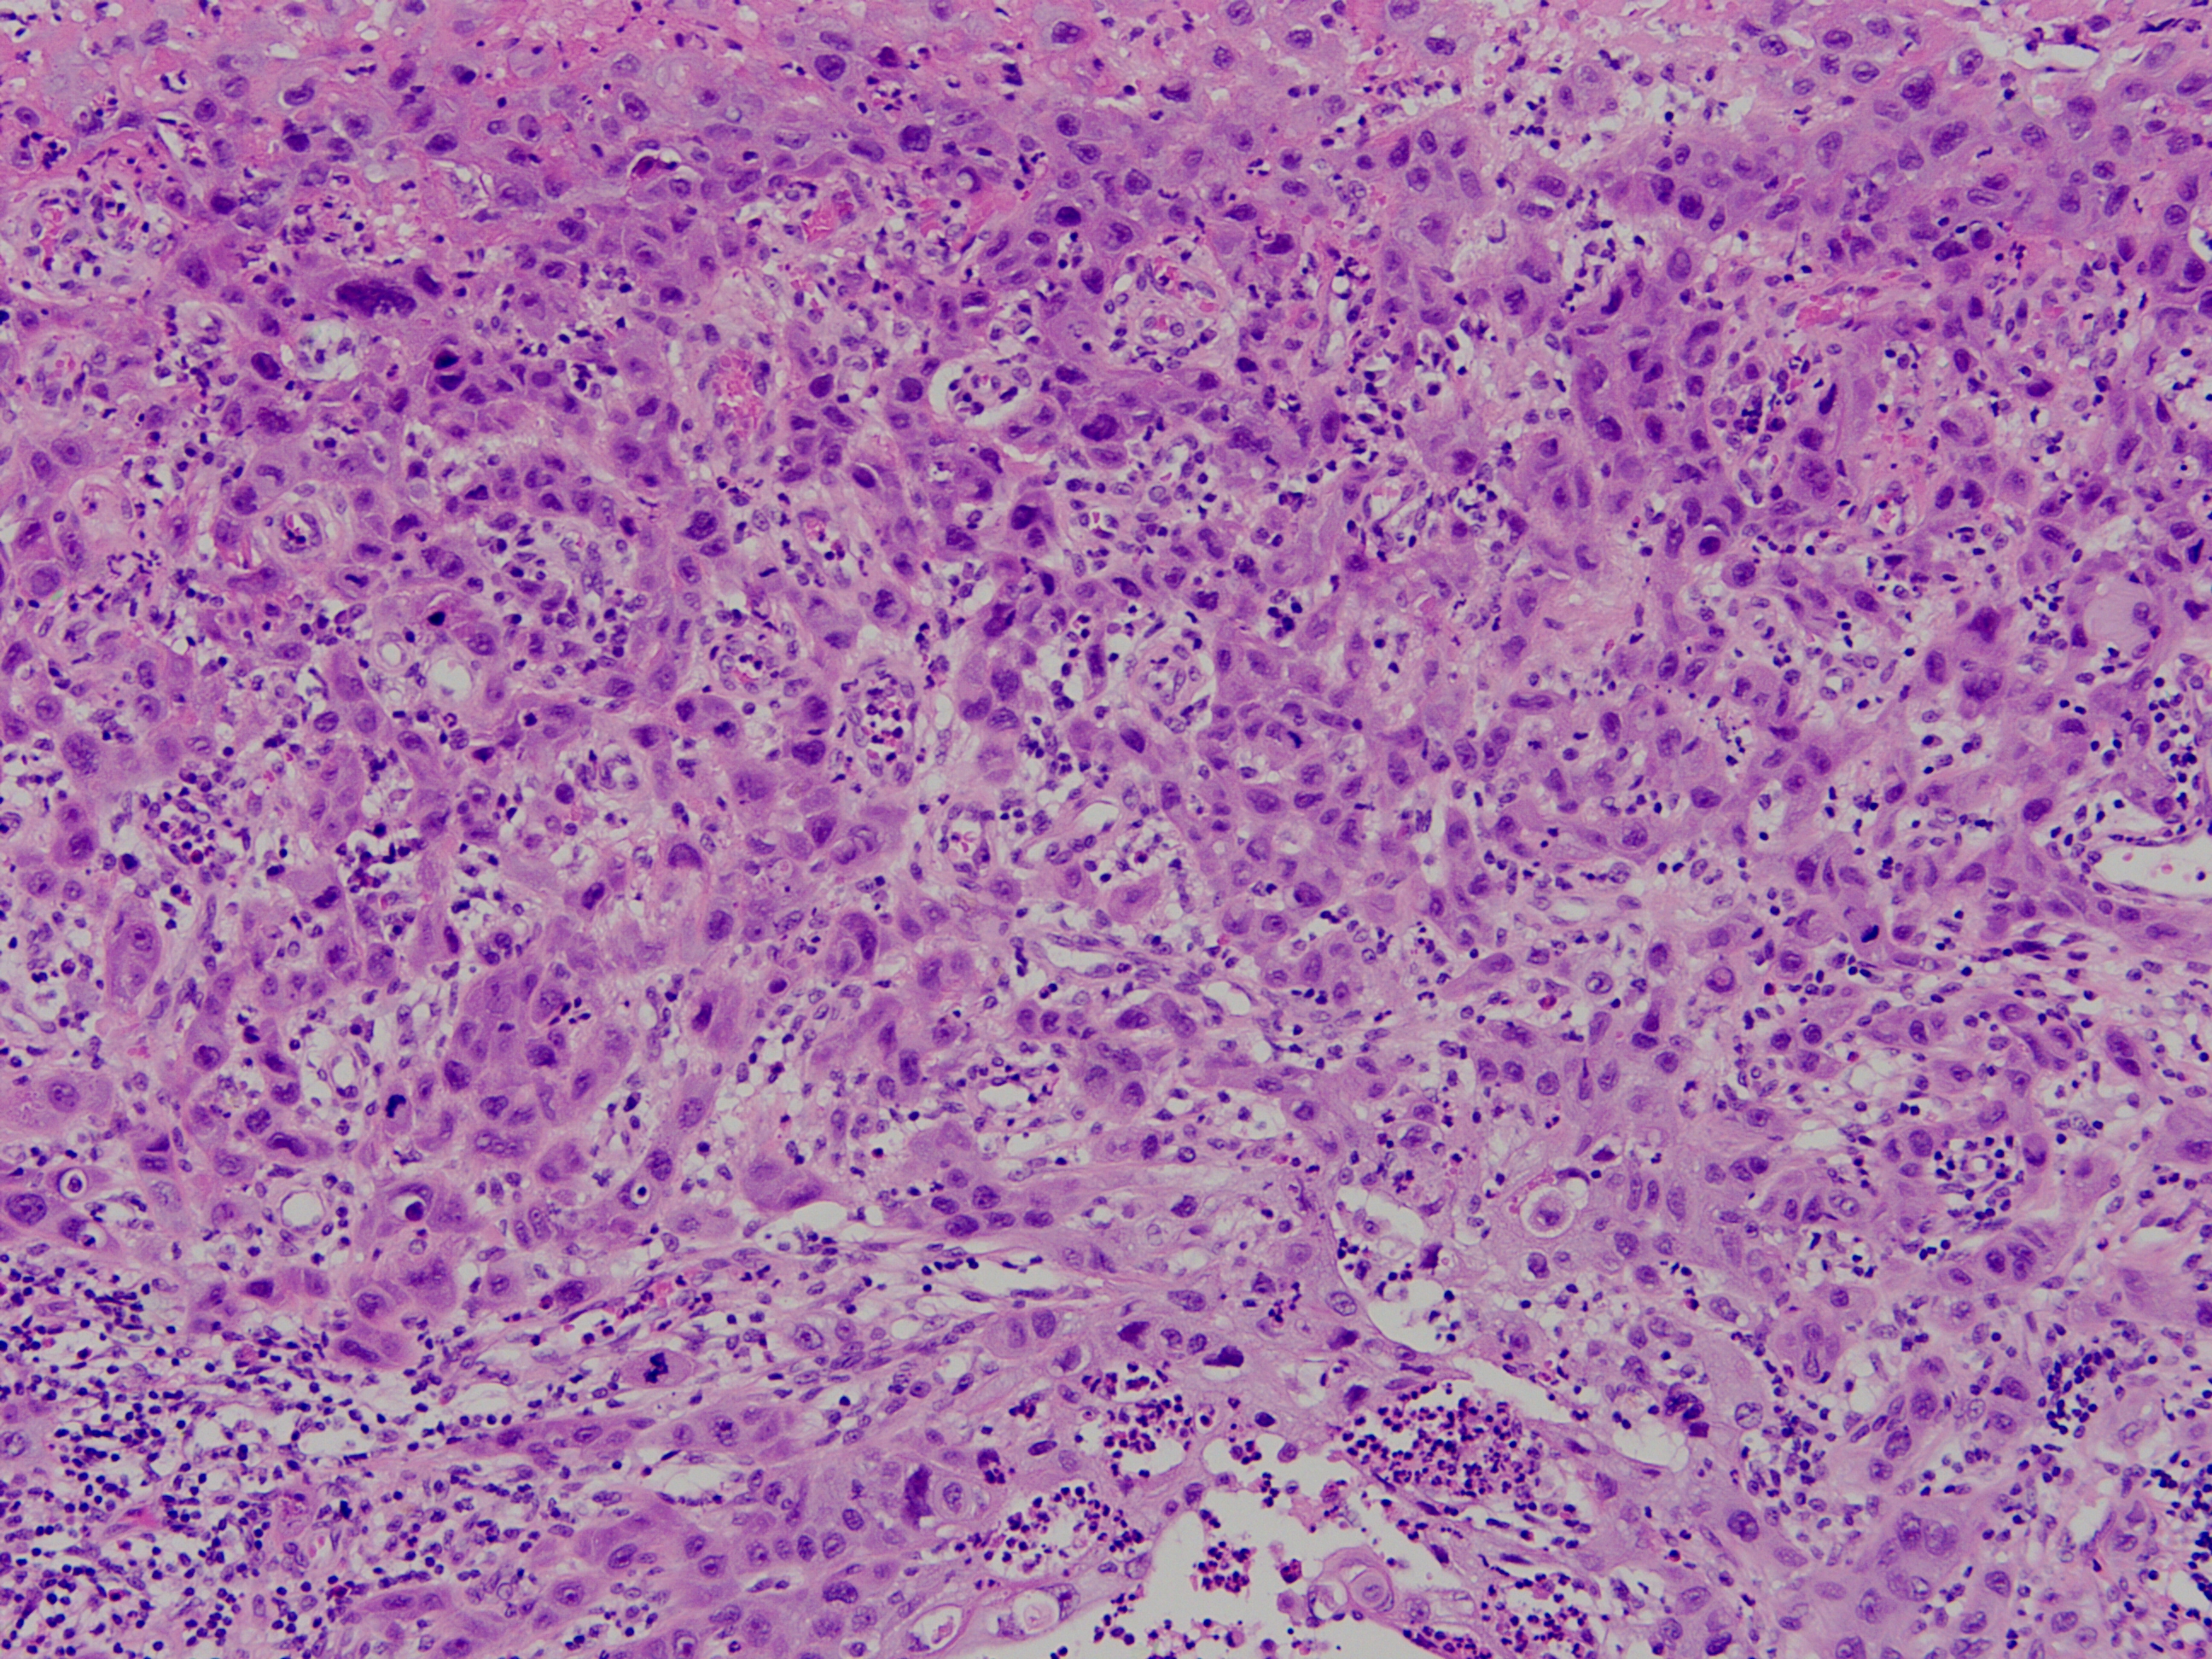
Above: 10× objective.
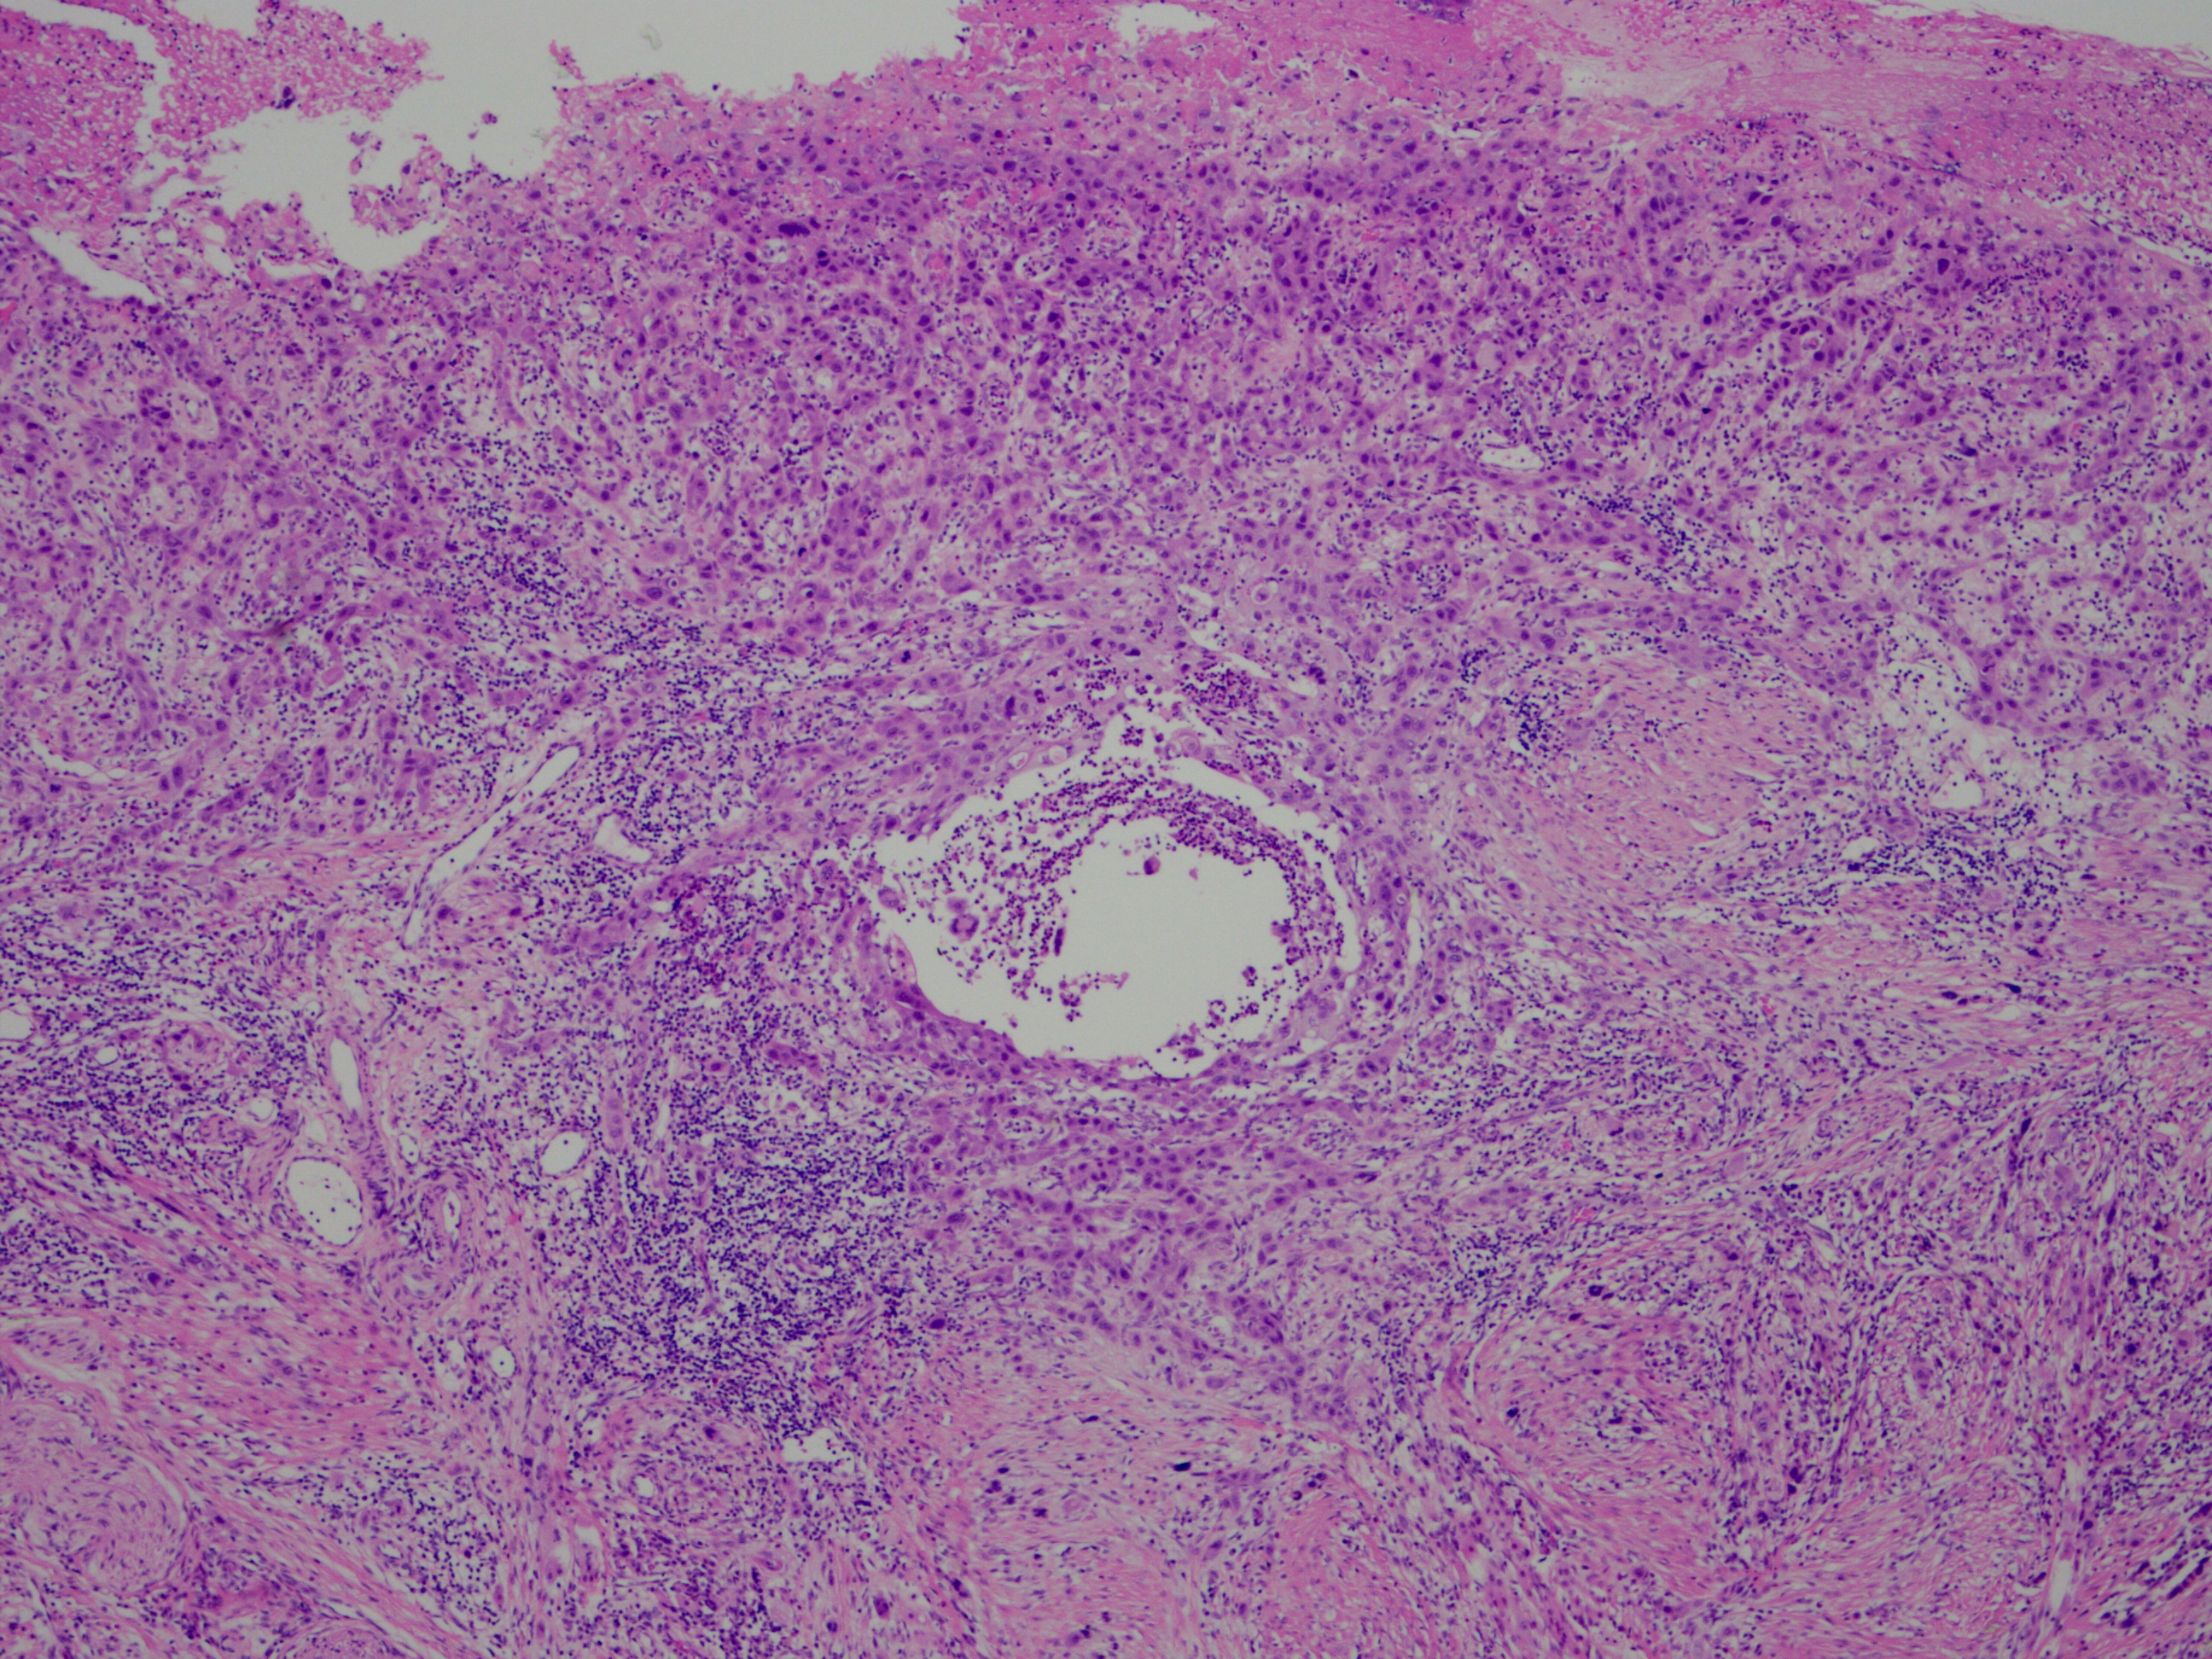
Above: 4× objective.
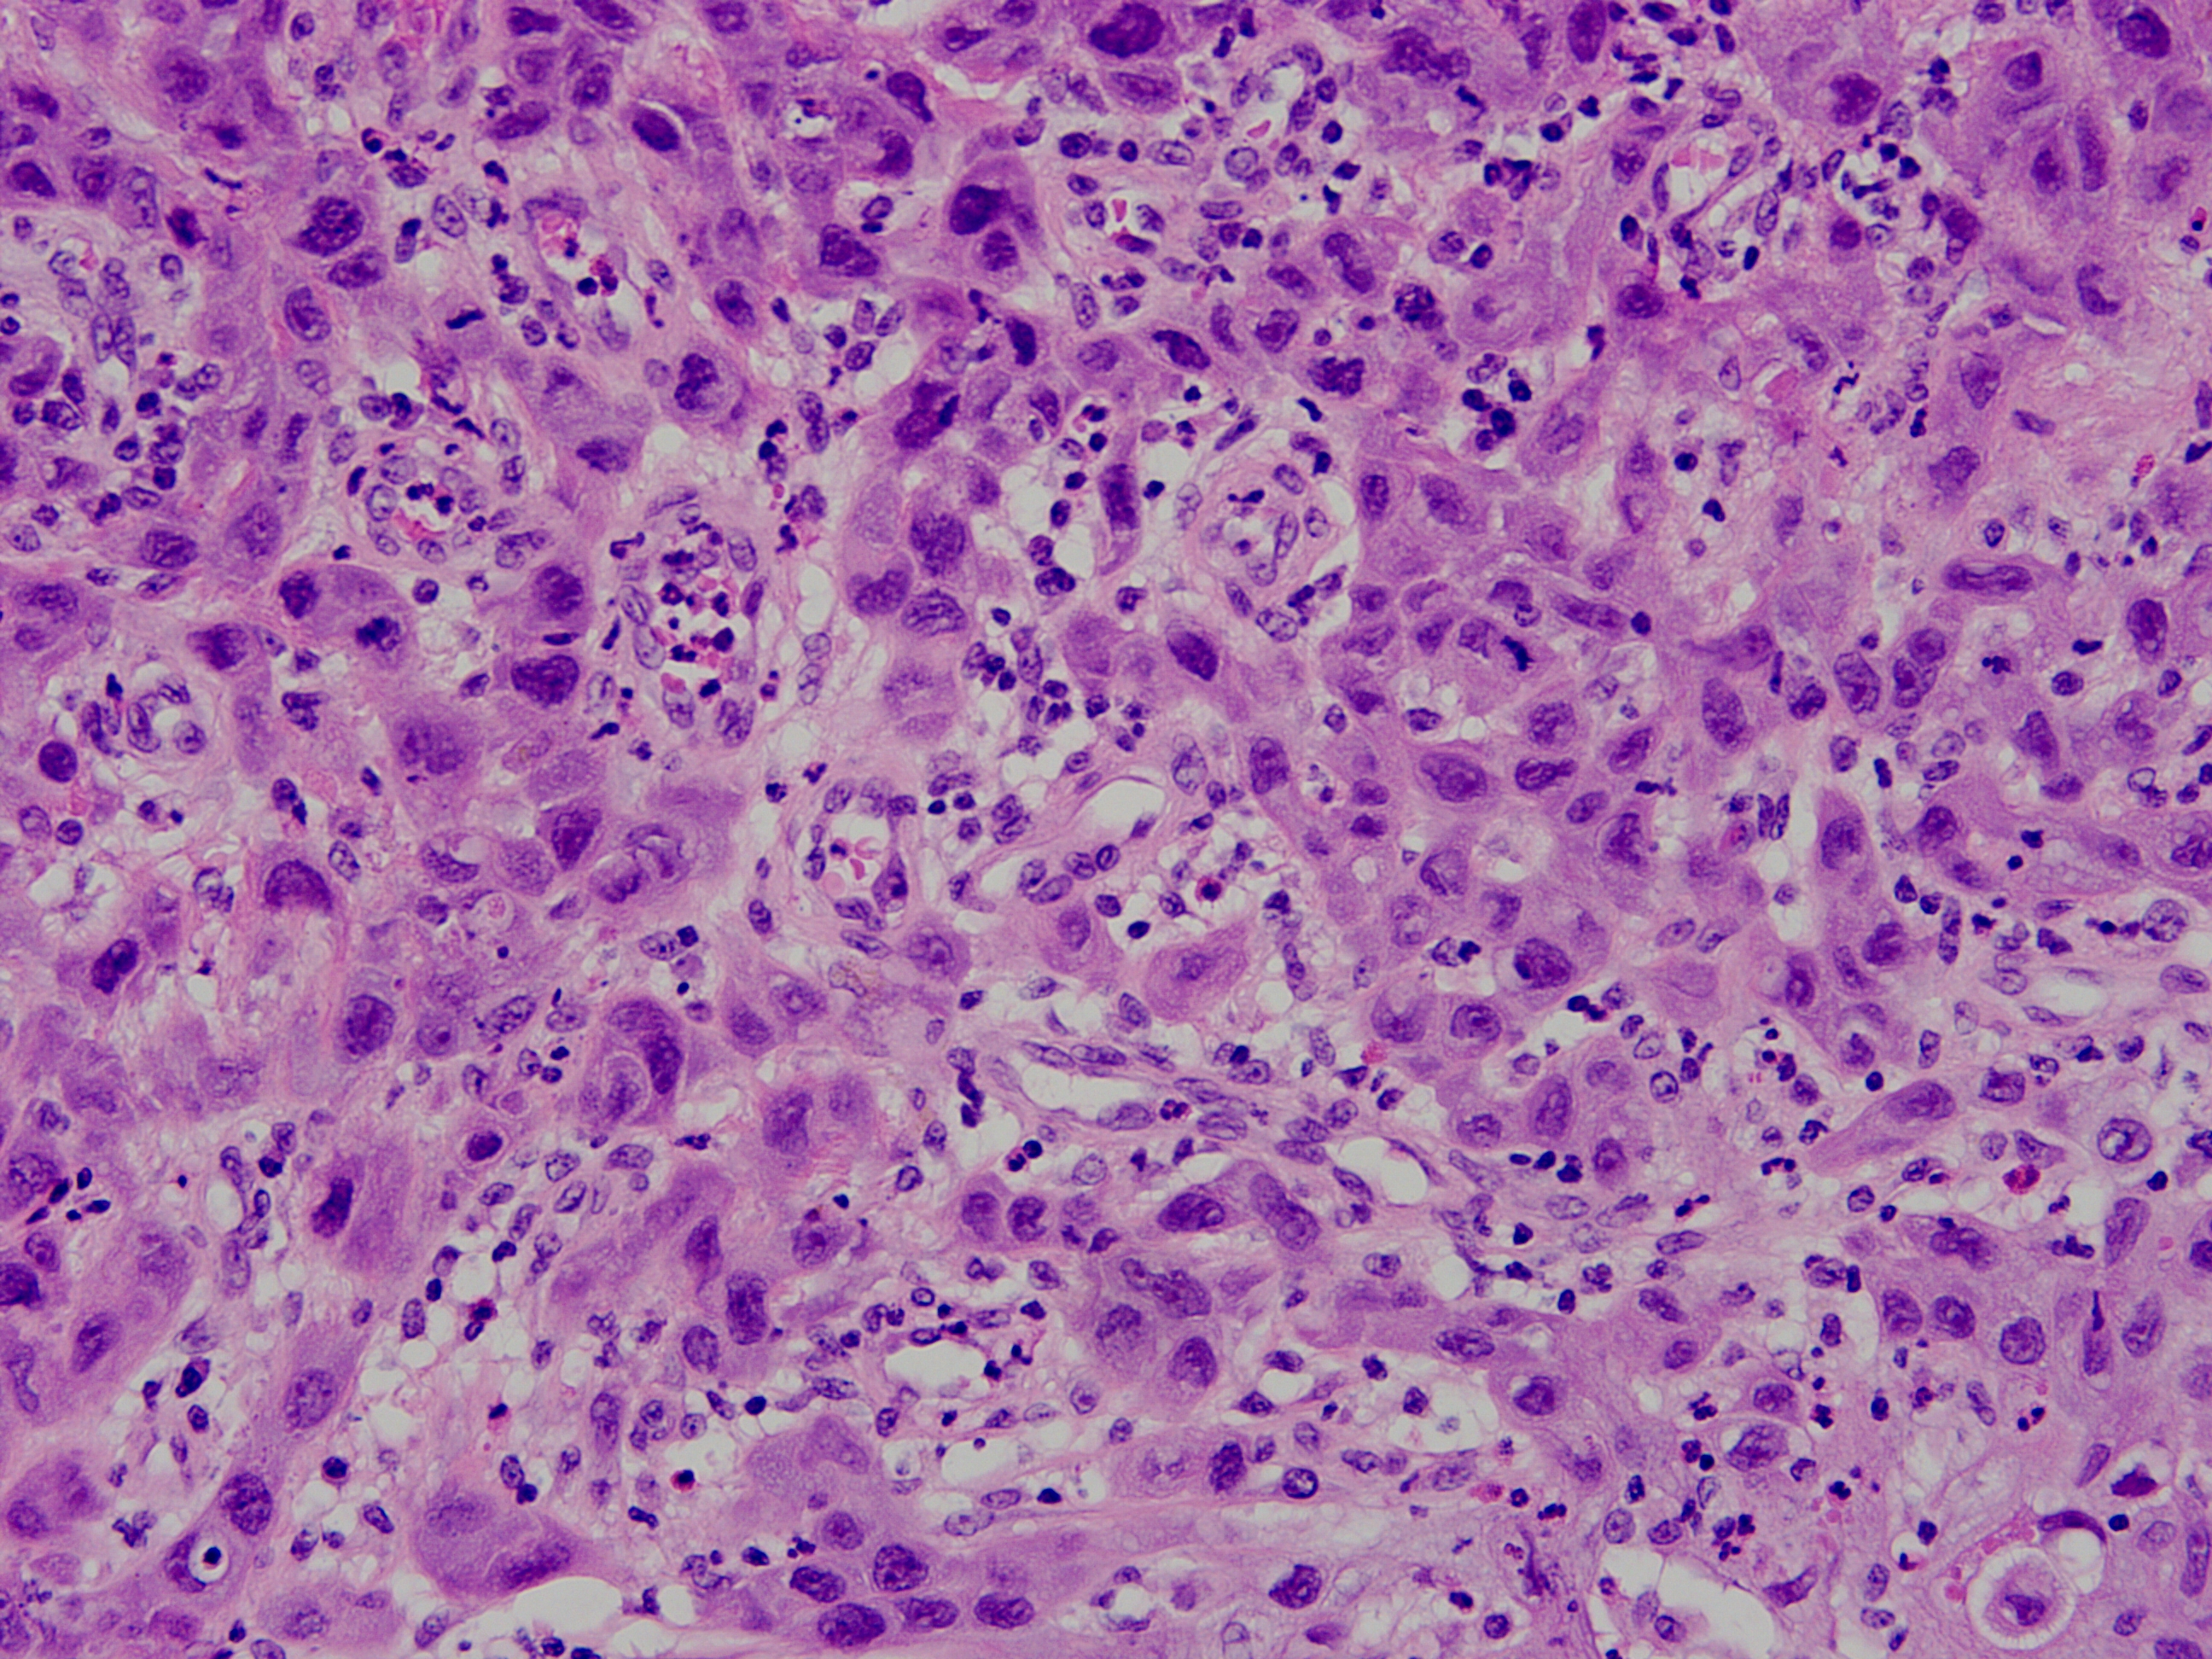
Above: 20× objective.
Histology of a lesion of the tongue (H&E). The pathologist photographed the tumor core.
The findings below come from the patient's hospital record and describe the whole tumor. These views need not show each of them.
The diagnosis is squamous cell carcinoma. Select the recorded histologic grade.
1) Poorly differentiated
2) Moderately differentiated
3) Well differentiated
Moderately differentiated (option 2).
There is no record of perineural invasion (PNI), intravascular tumor emboli or regional lymph node metastasis. The record gives the surgical margin as negative.